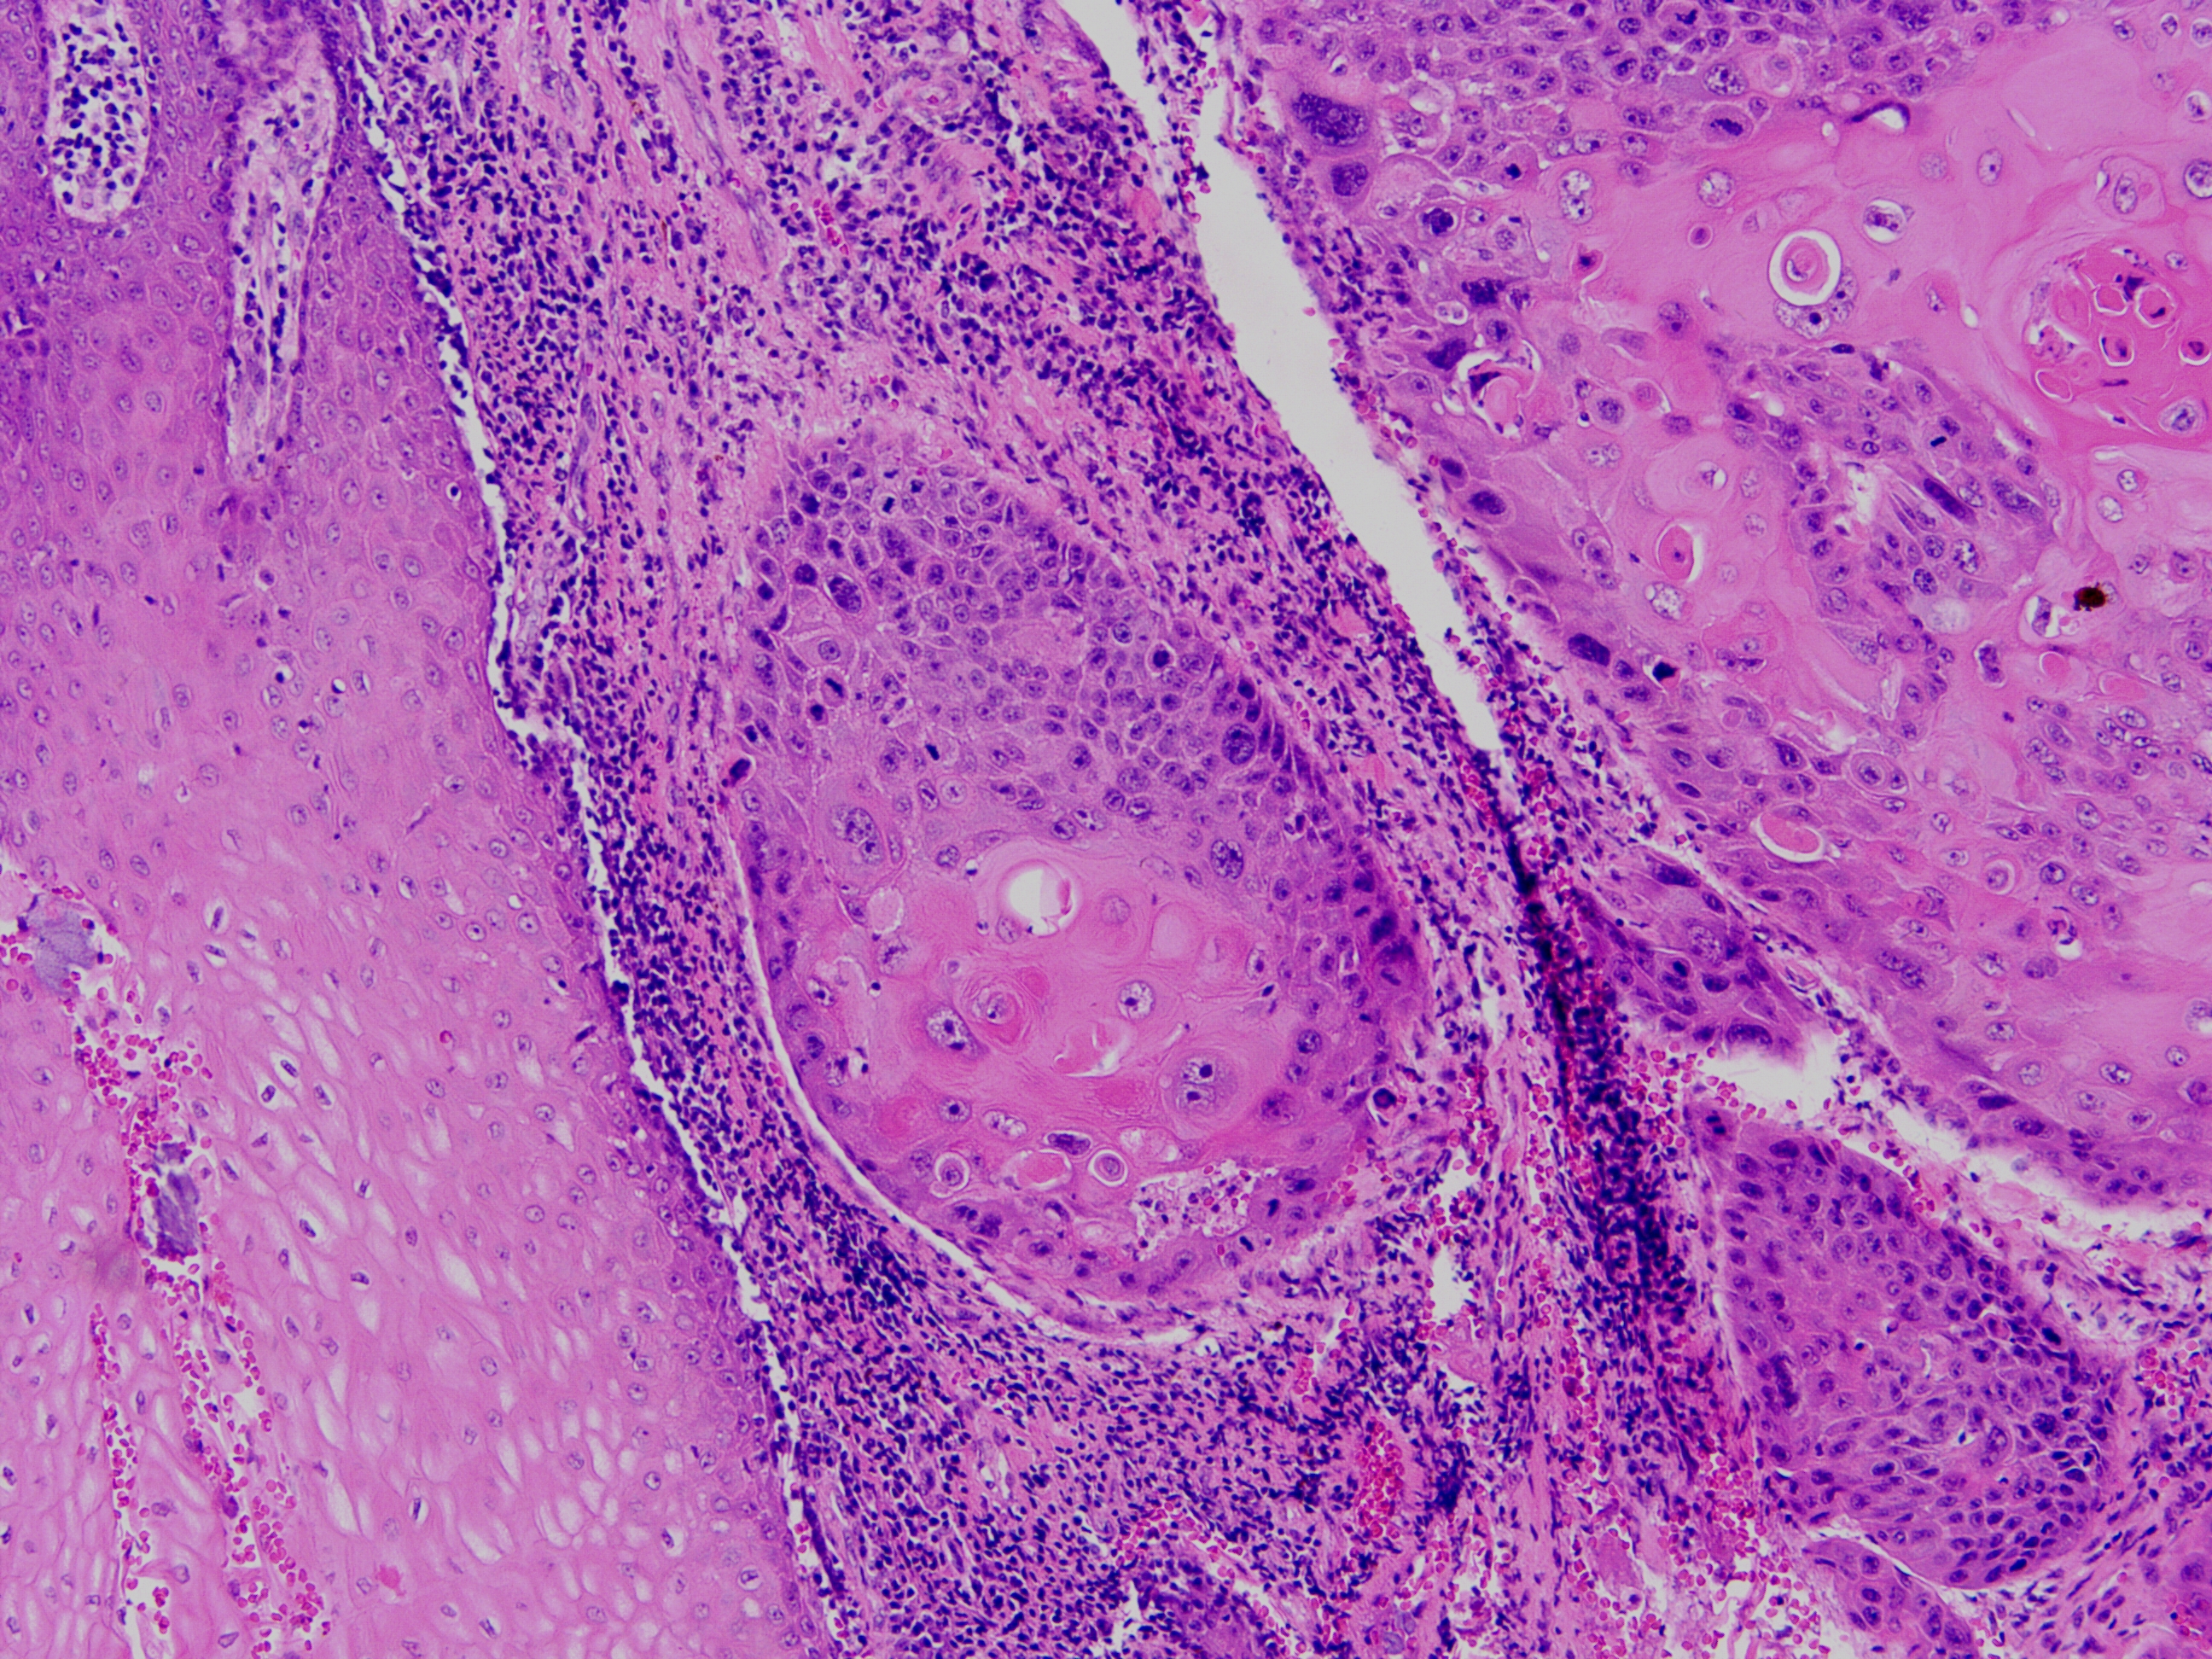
Image 1: H&E stain, 10× objective.
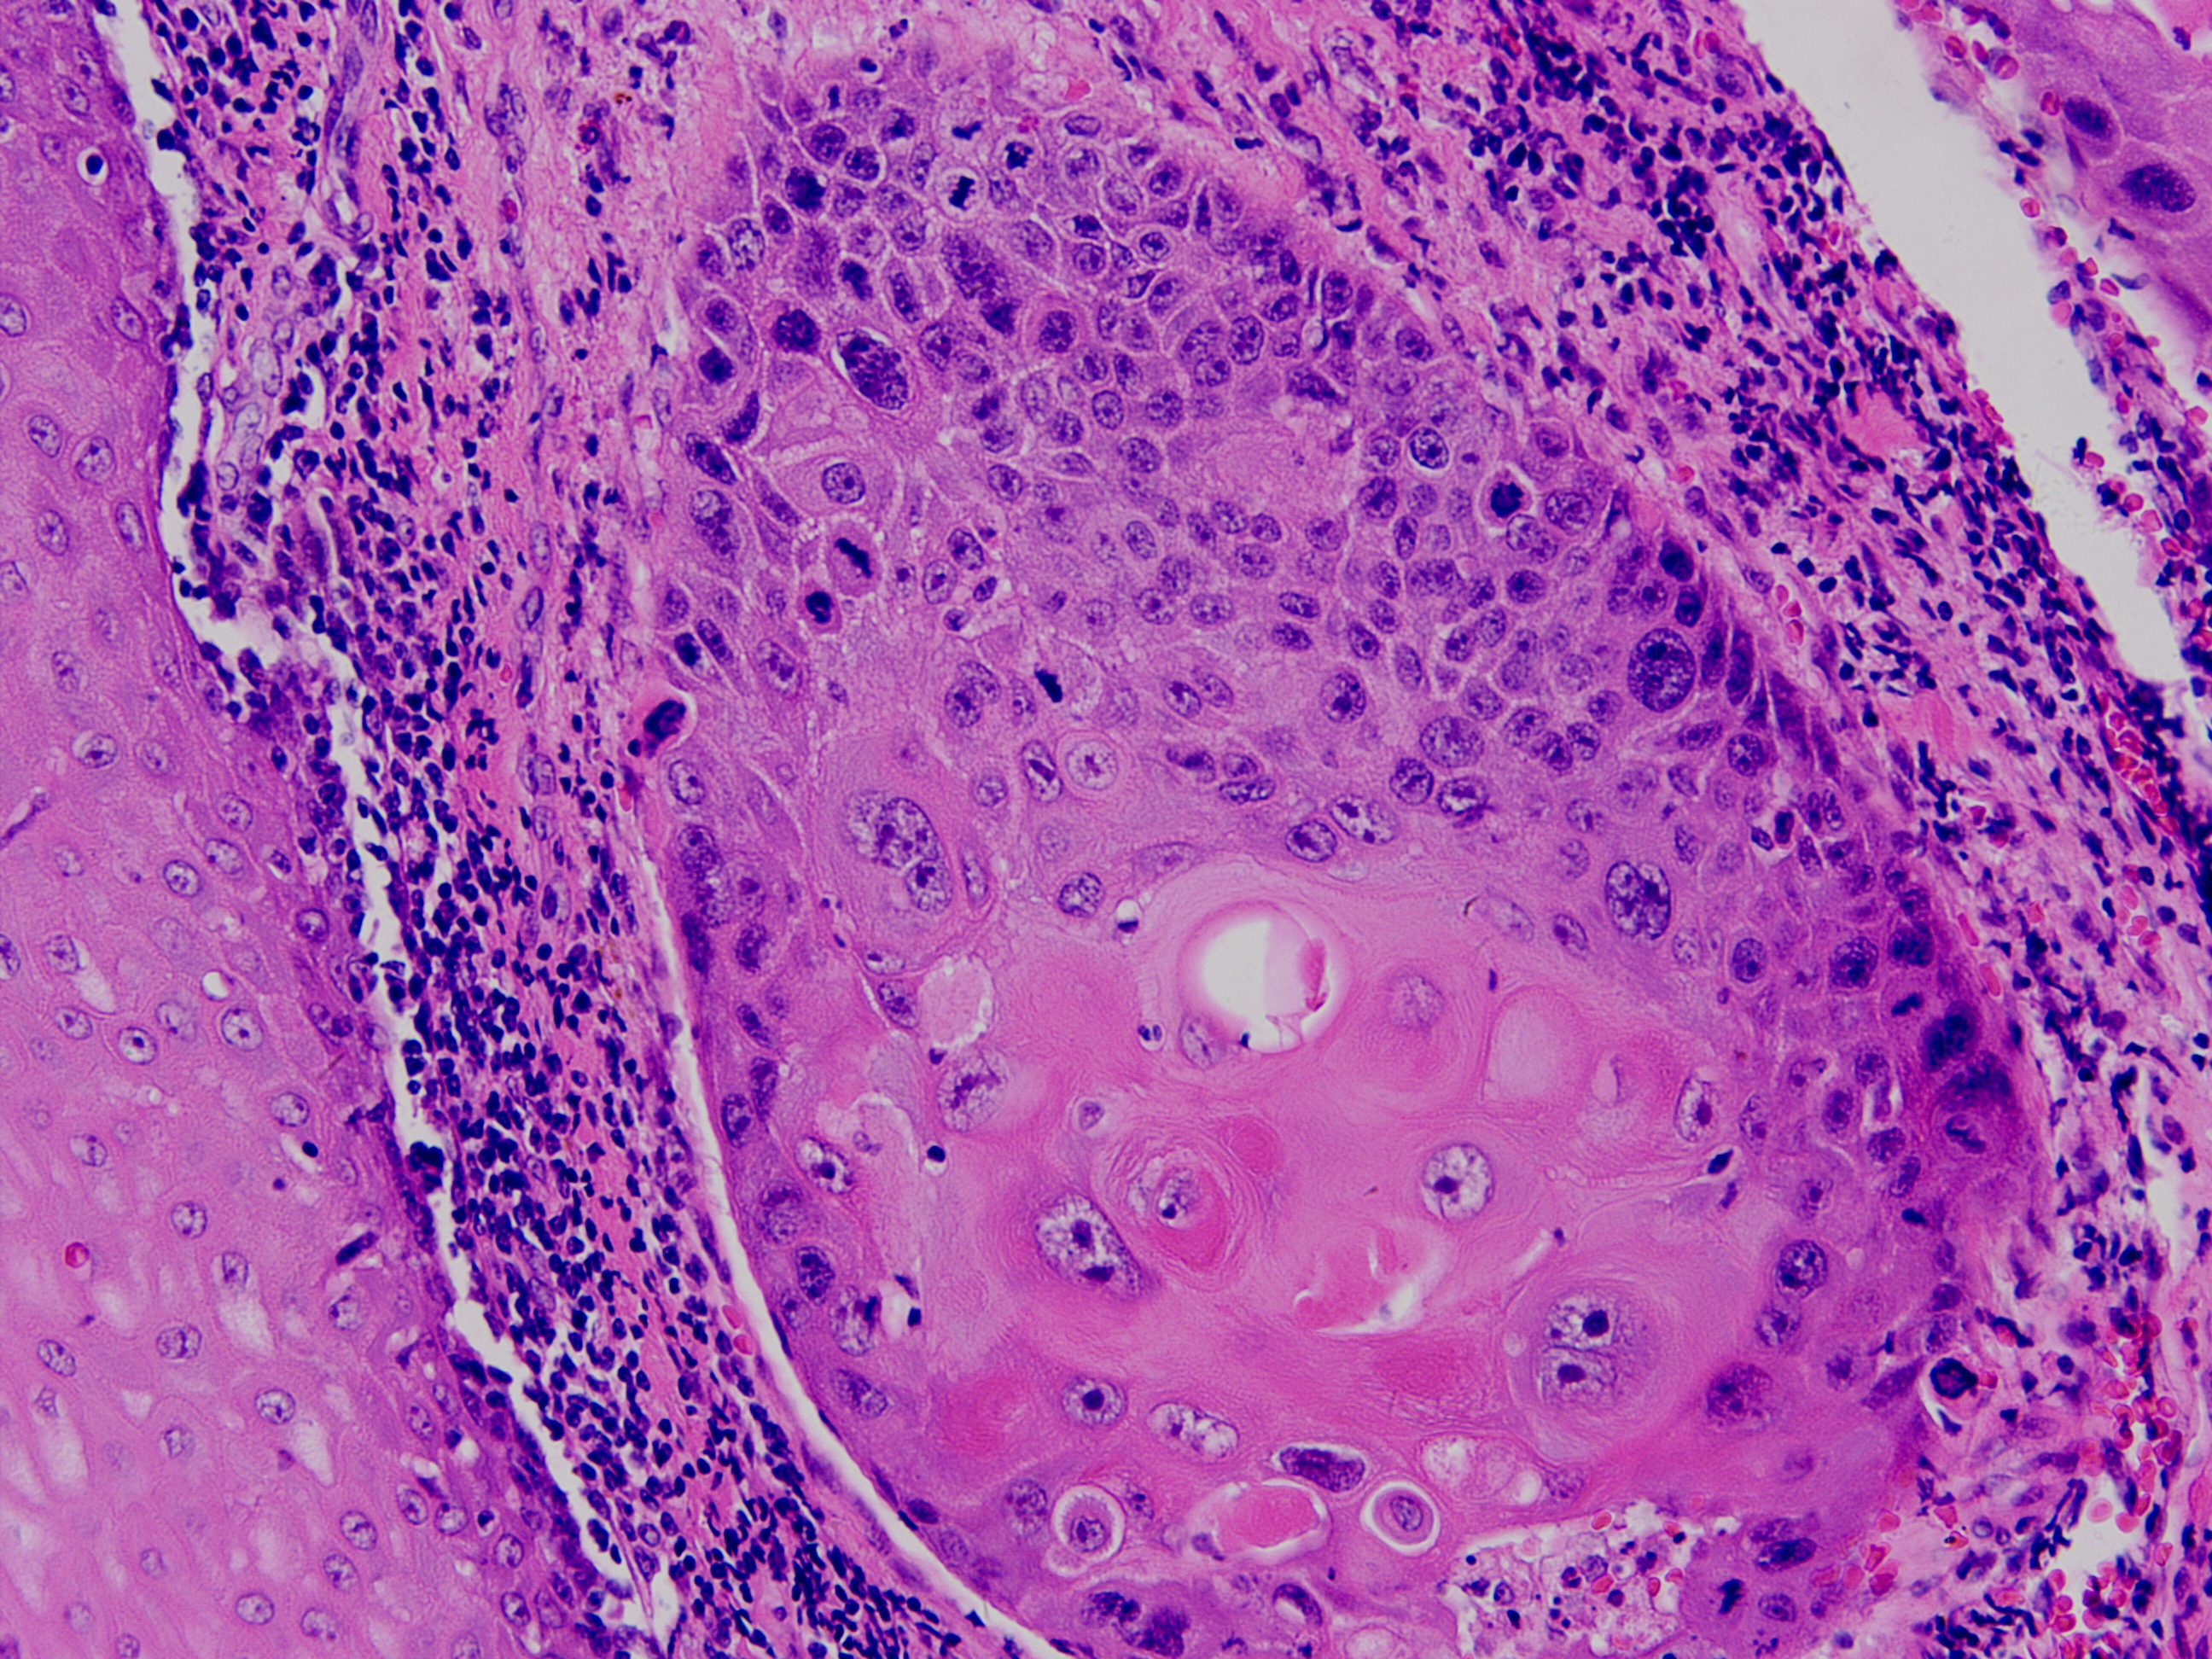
Image 2: H&E stain, 20× objective.
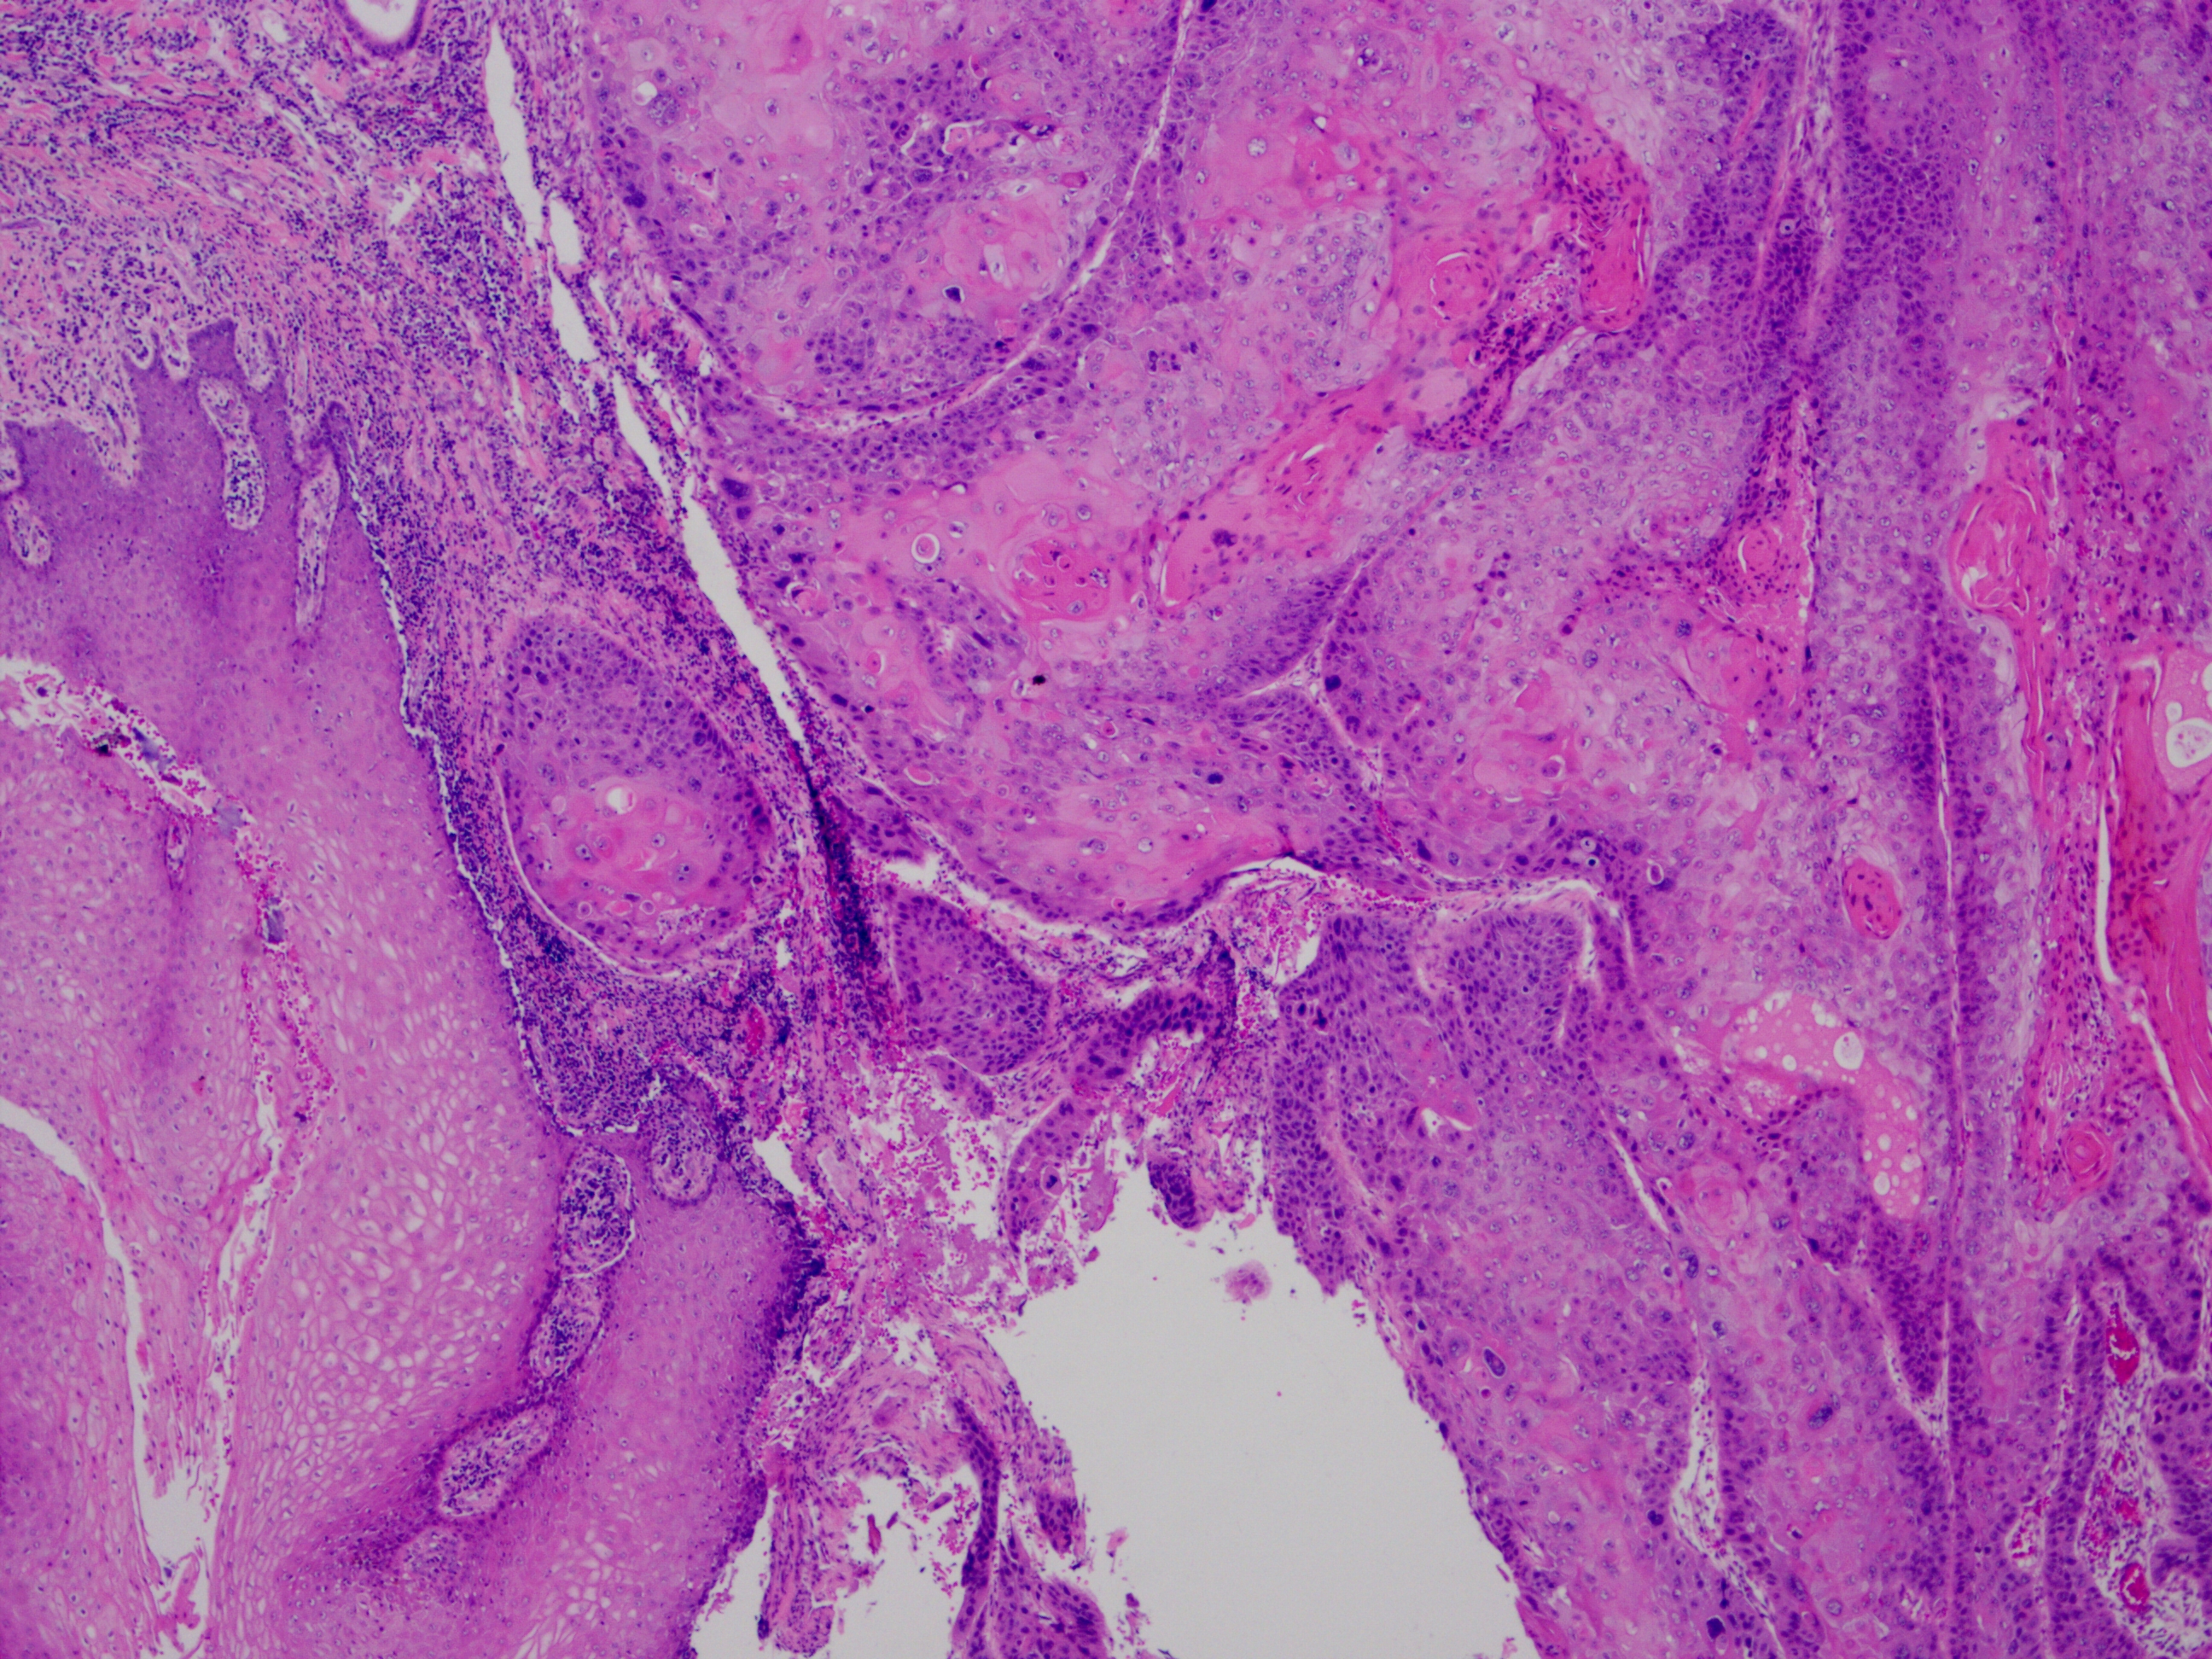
Image 3: H&E stain, 4× objective.
Paraffin section from the floor of the mouth, H&E: three views of one area from the tumor.
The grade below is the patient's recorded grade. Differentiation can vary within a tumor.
The recorded diagnosis is well differentiated squamous cell carcinoma of the floor of the mouth.